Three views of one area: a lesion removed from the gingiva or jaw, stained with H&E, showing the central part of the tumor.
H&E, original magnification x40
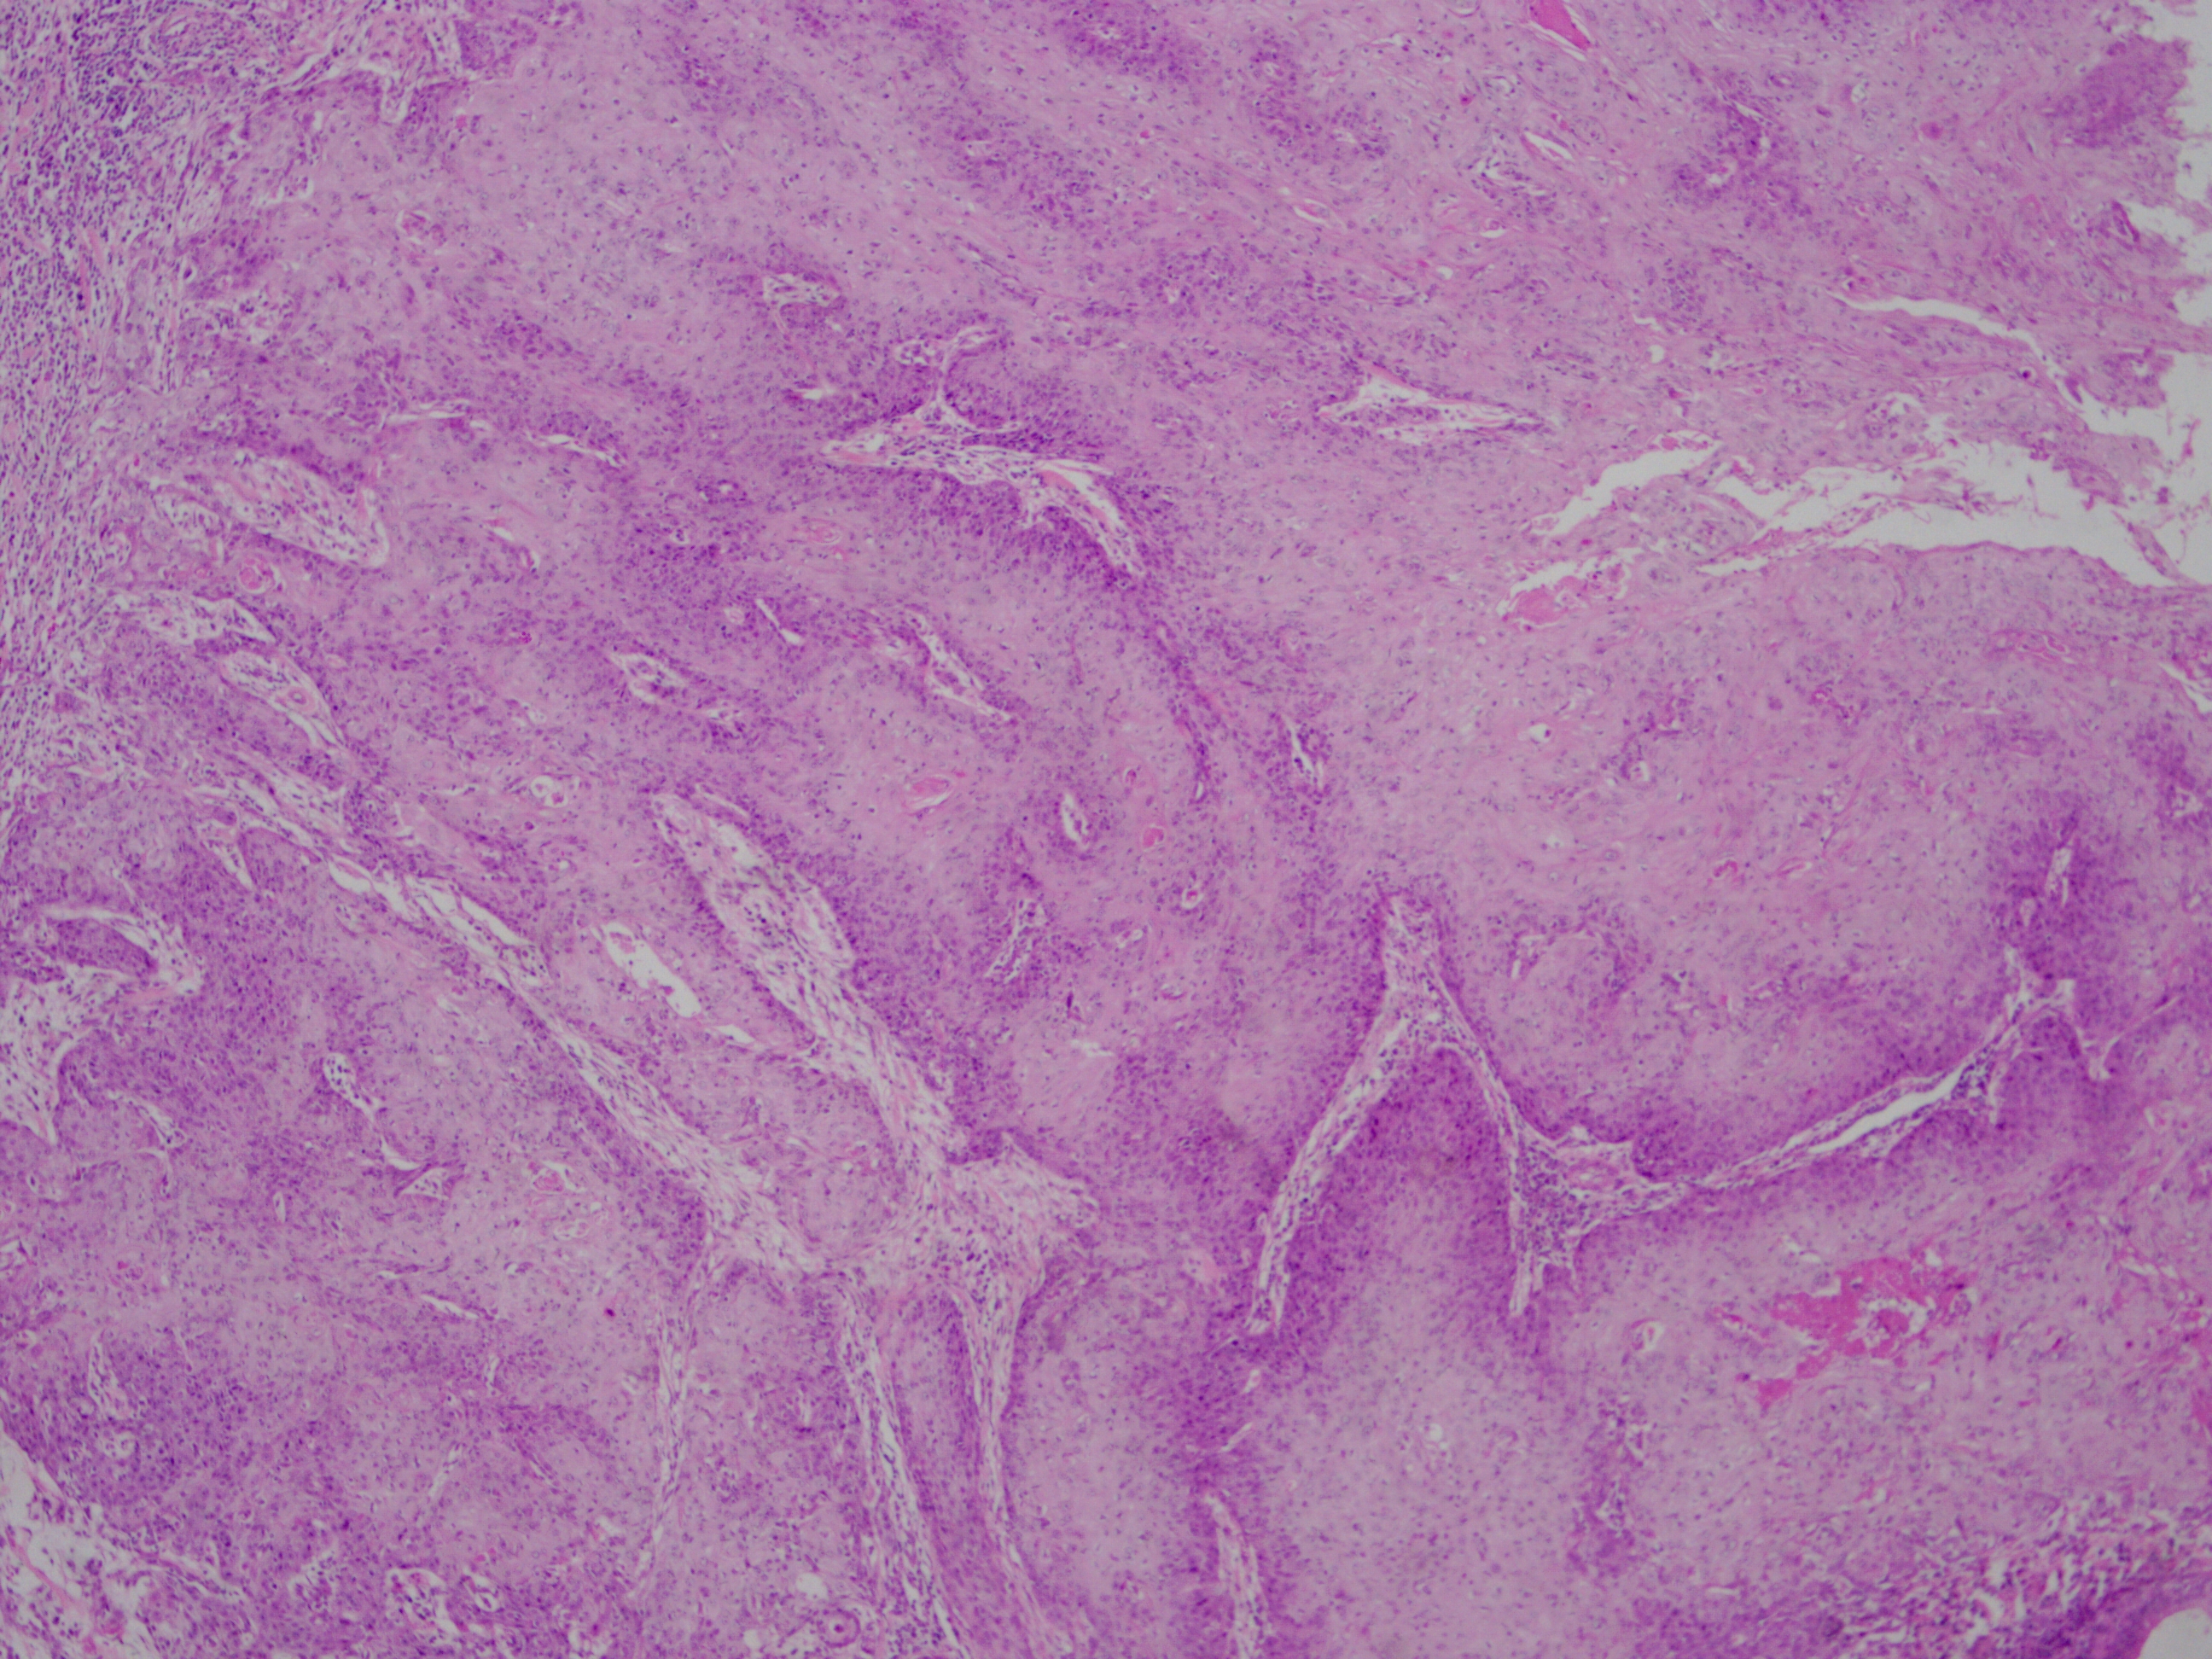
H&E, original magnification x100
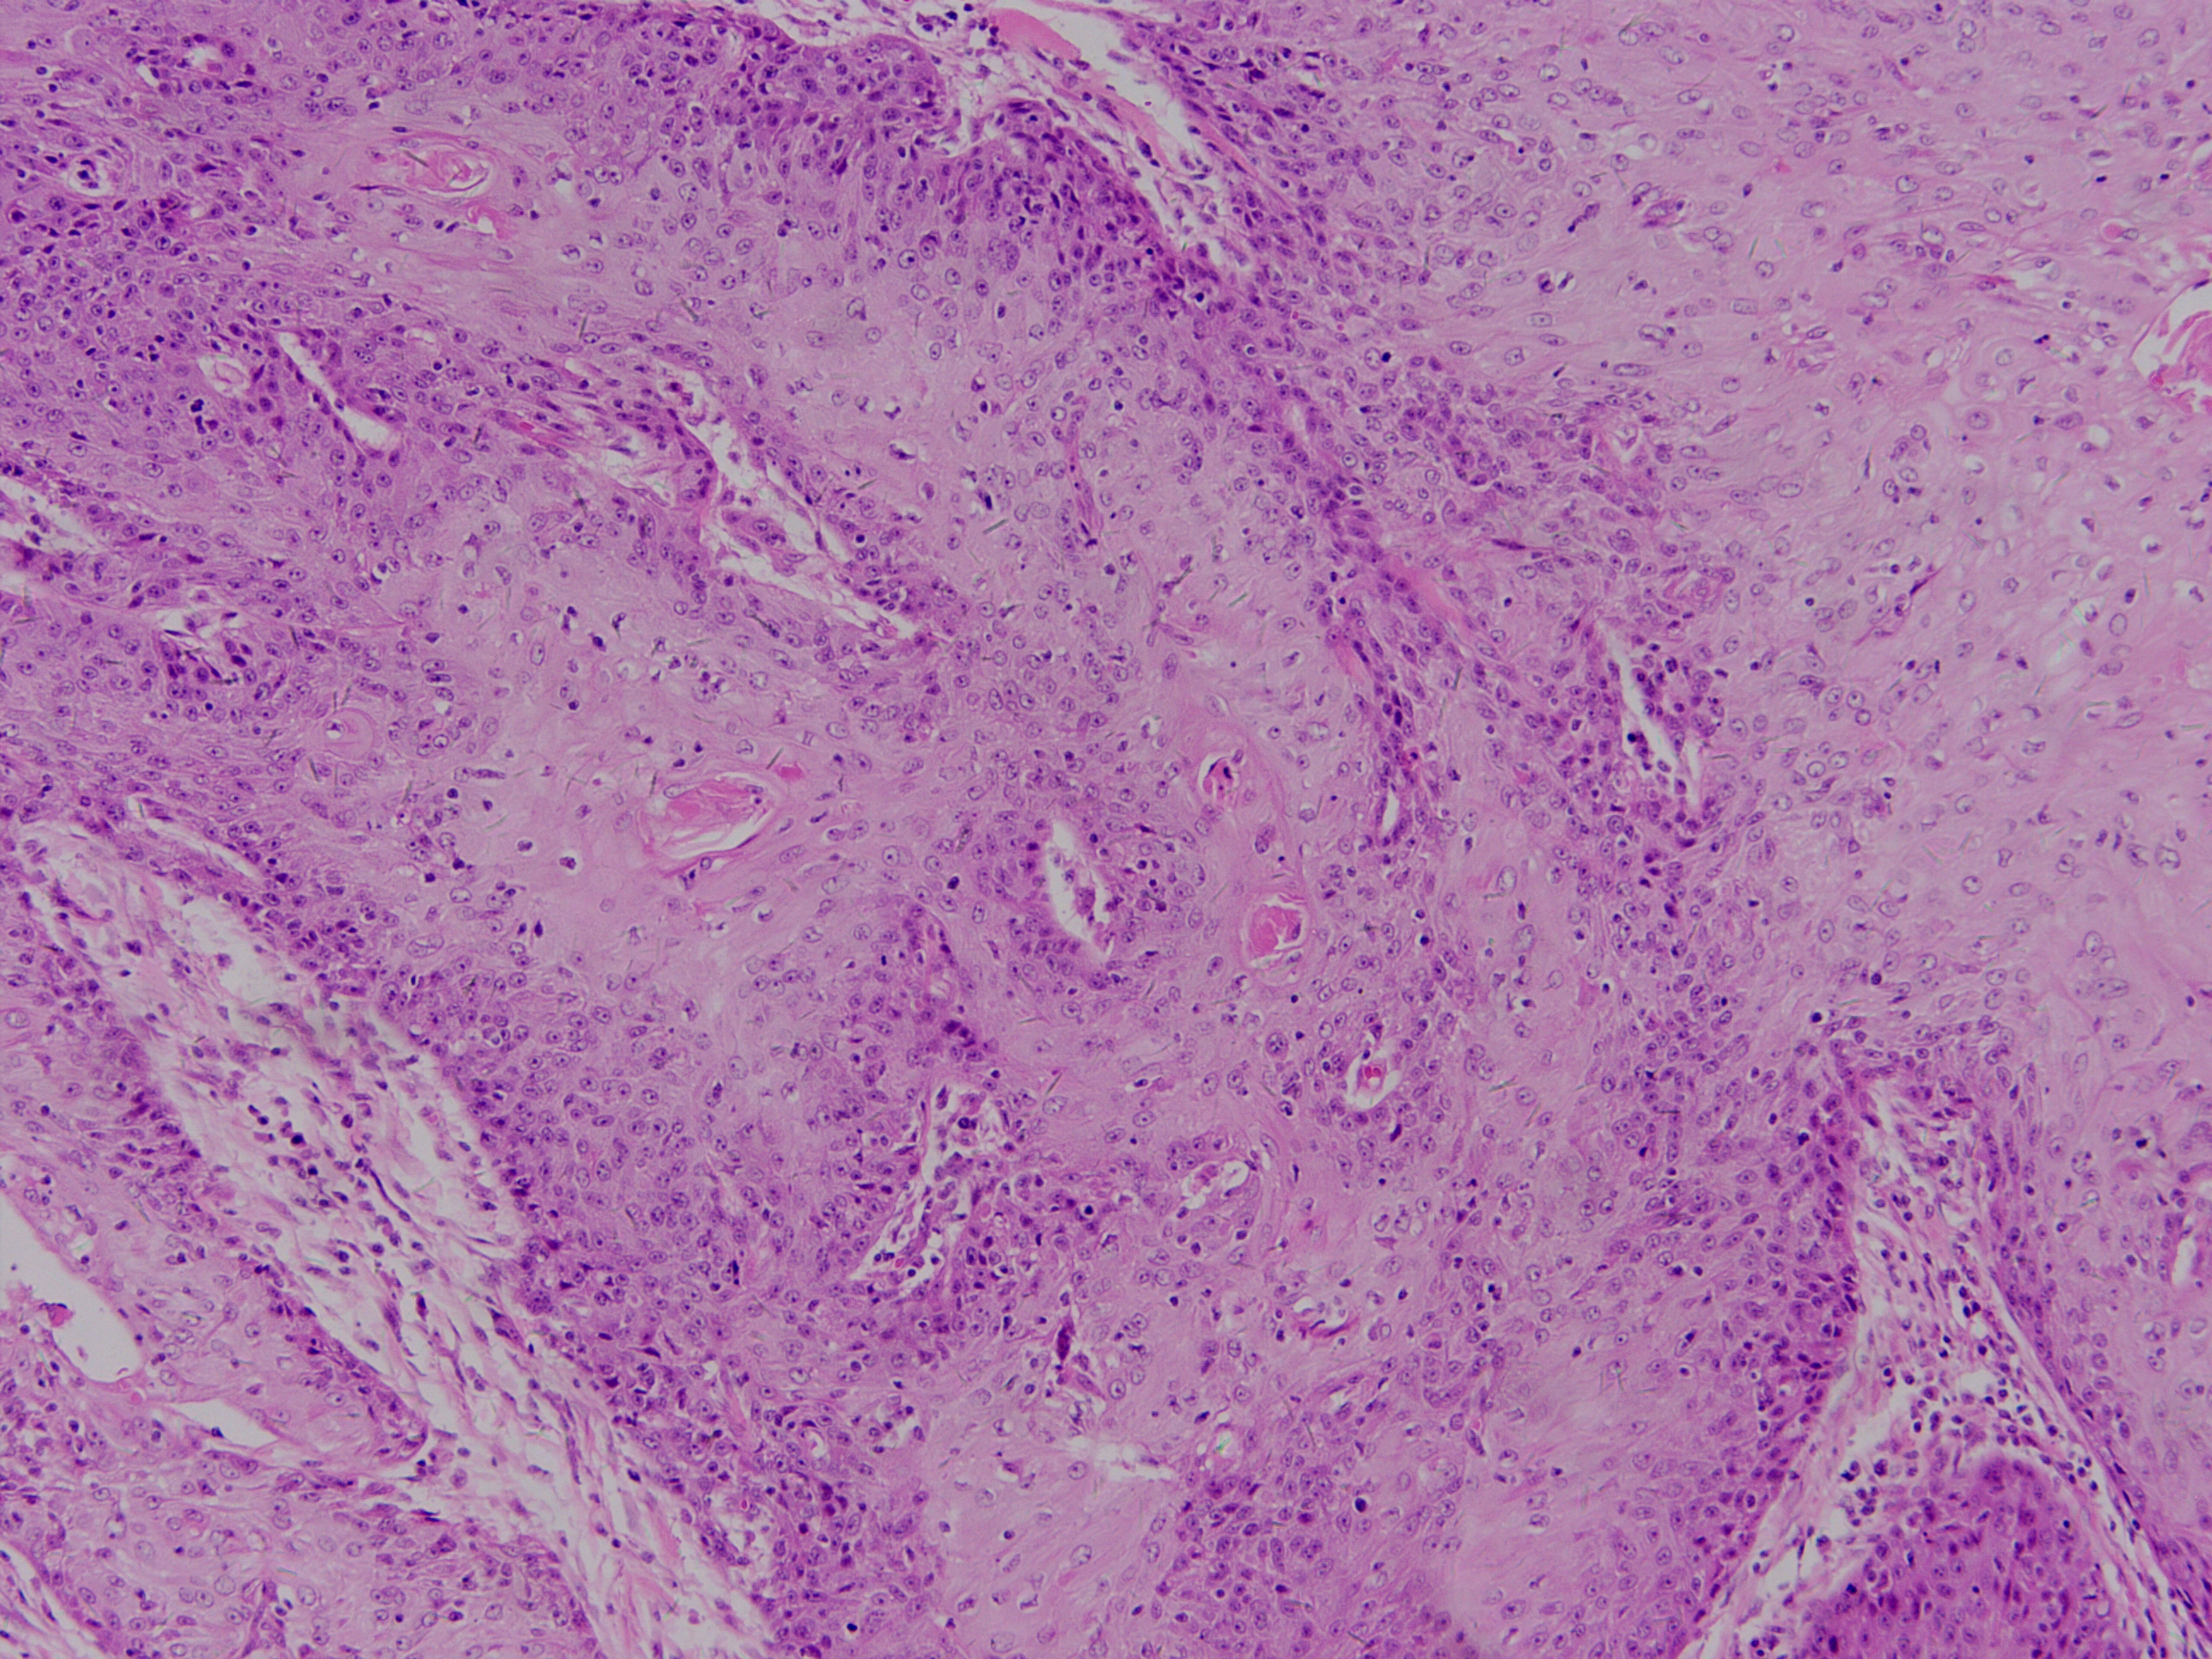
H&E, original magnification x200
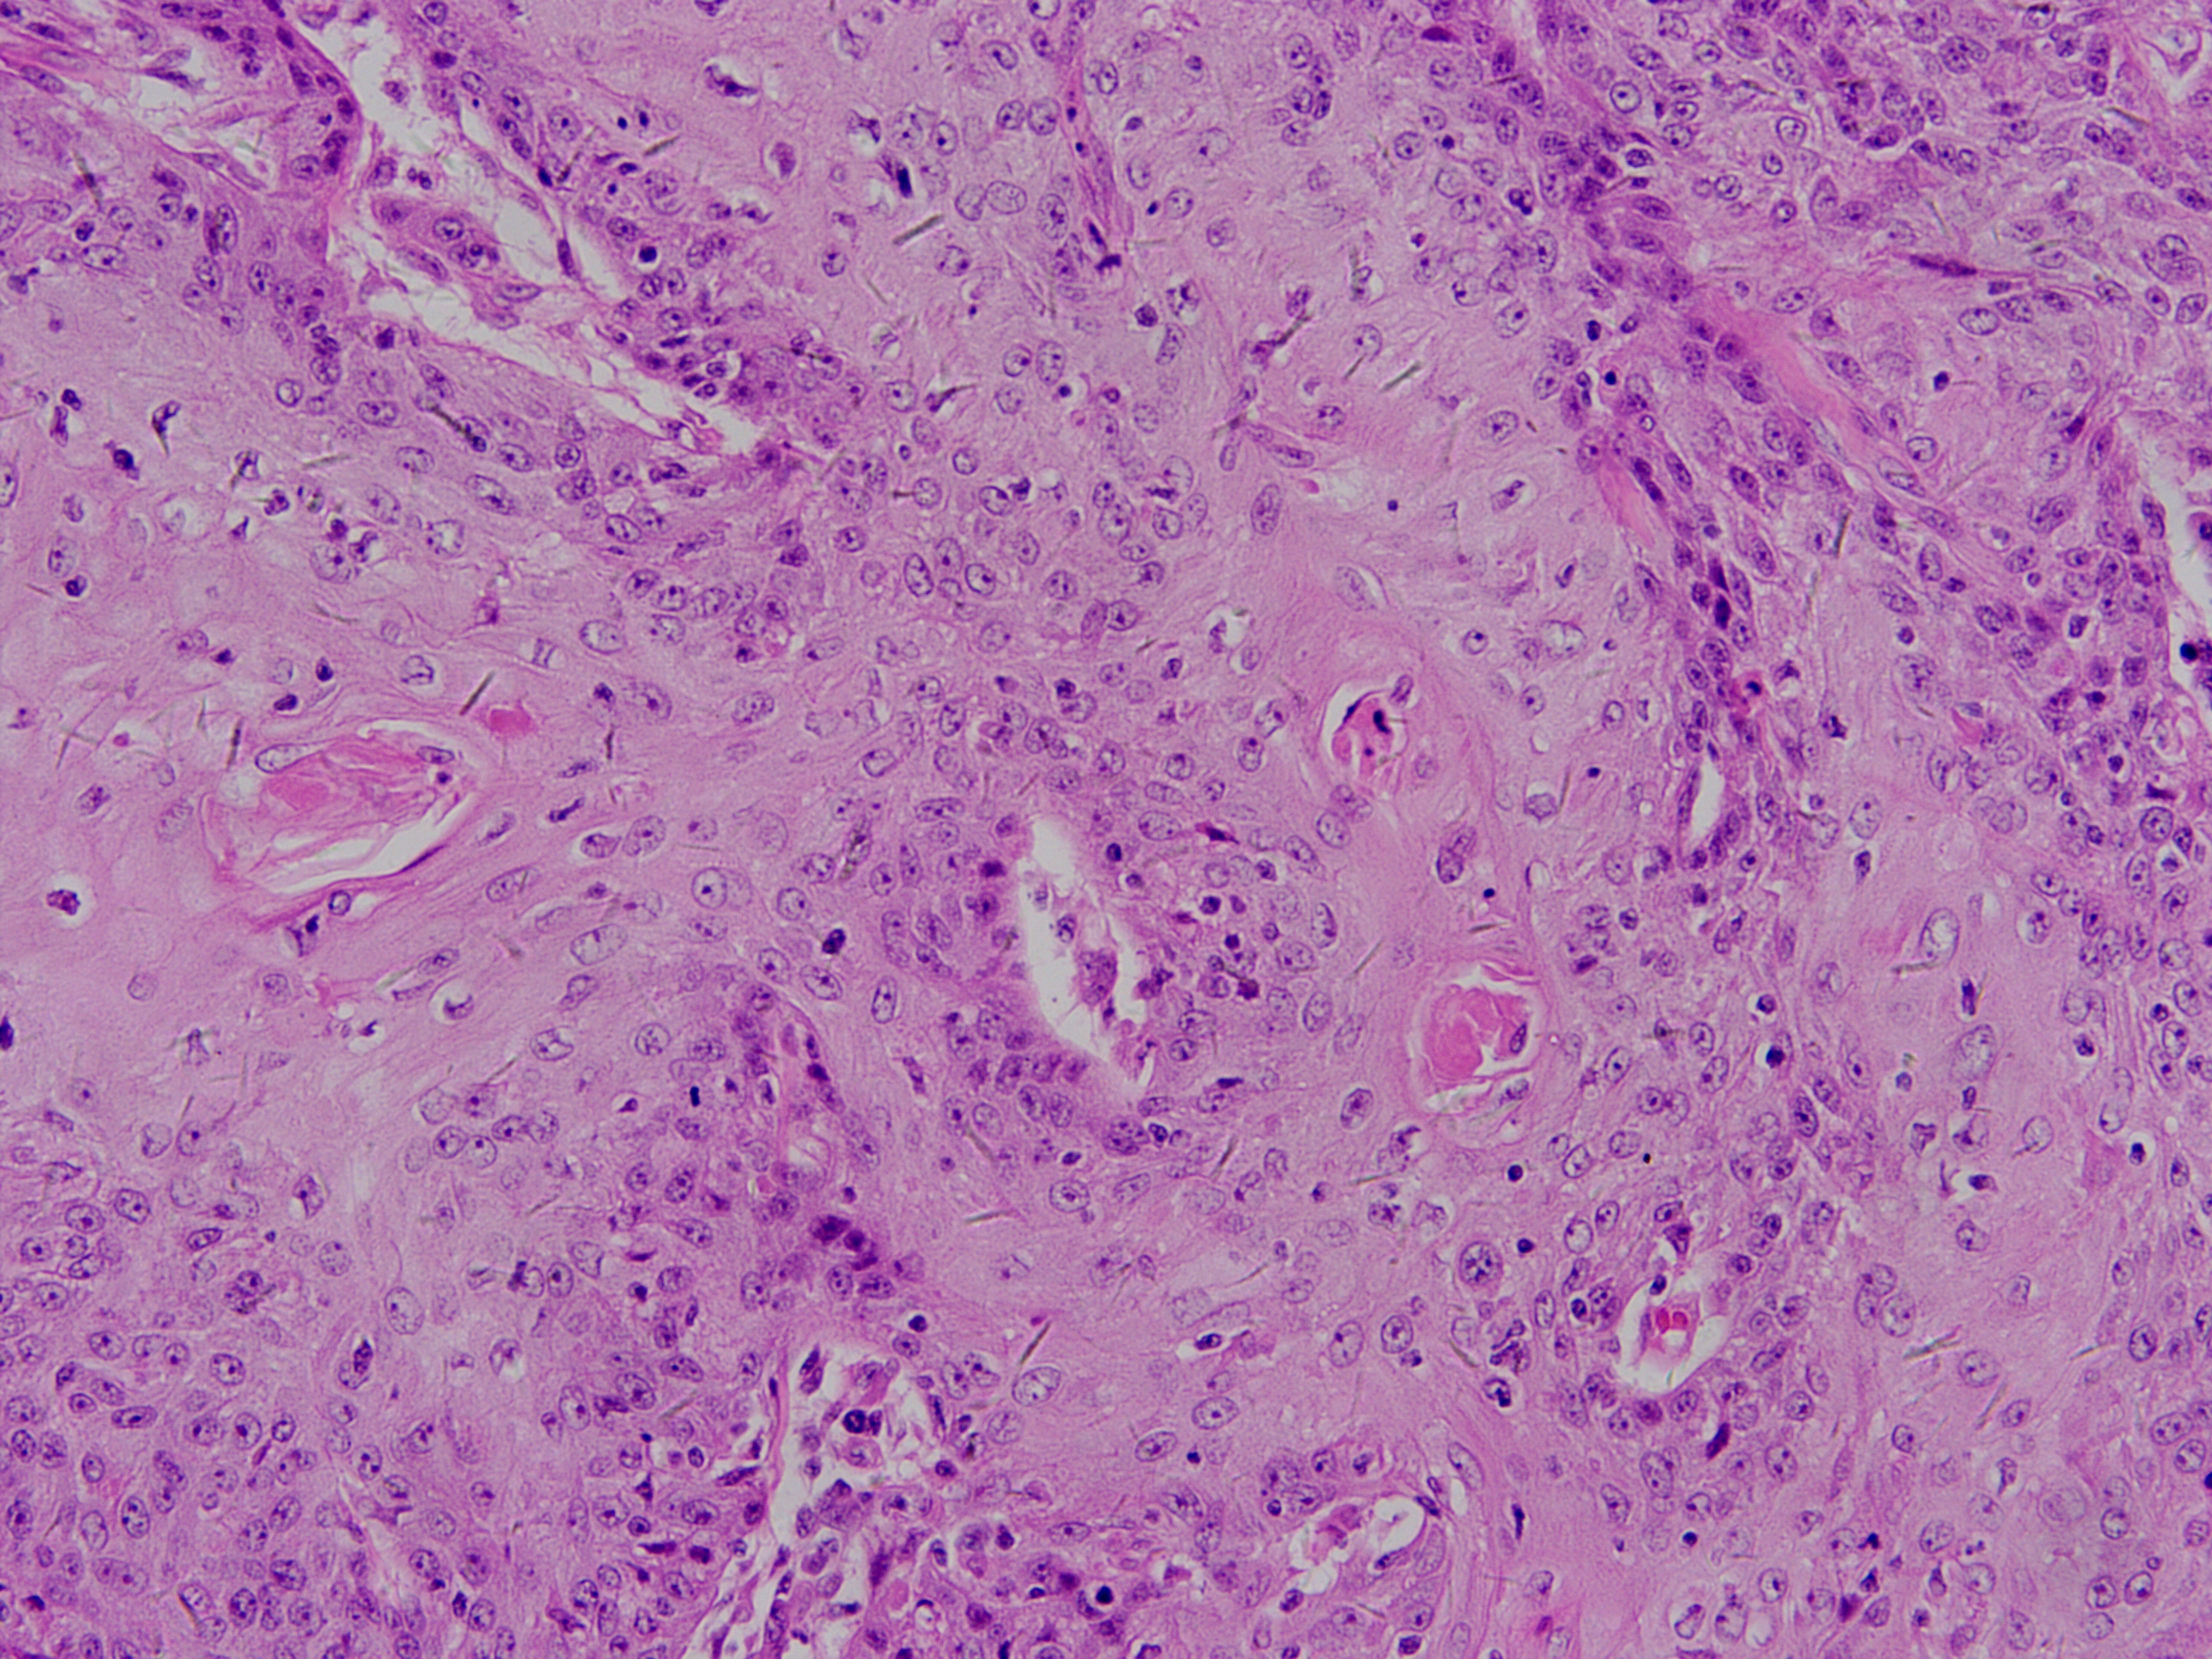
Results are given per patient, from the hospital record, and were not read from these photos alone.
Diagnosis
Moderately differentiated oral squamous cell carcinoma.
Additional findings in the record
The record shows no perineural invasion (PNI), vascular invasion or regional lymph node metastasis. The resection margin was clear of tumor.